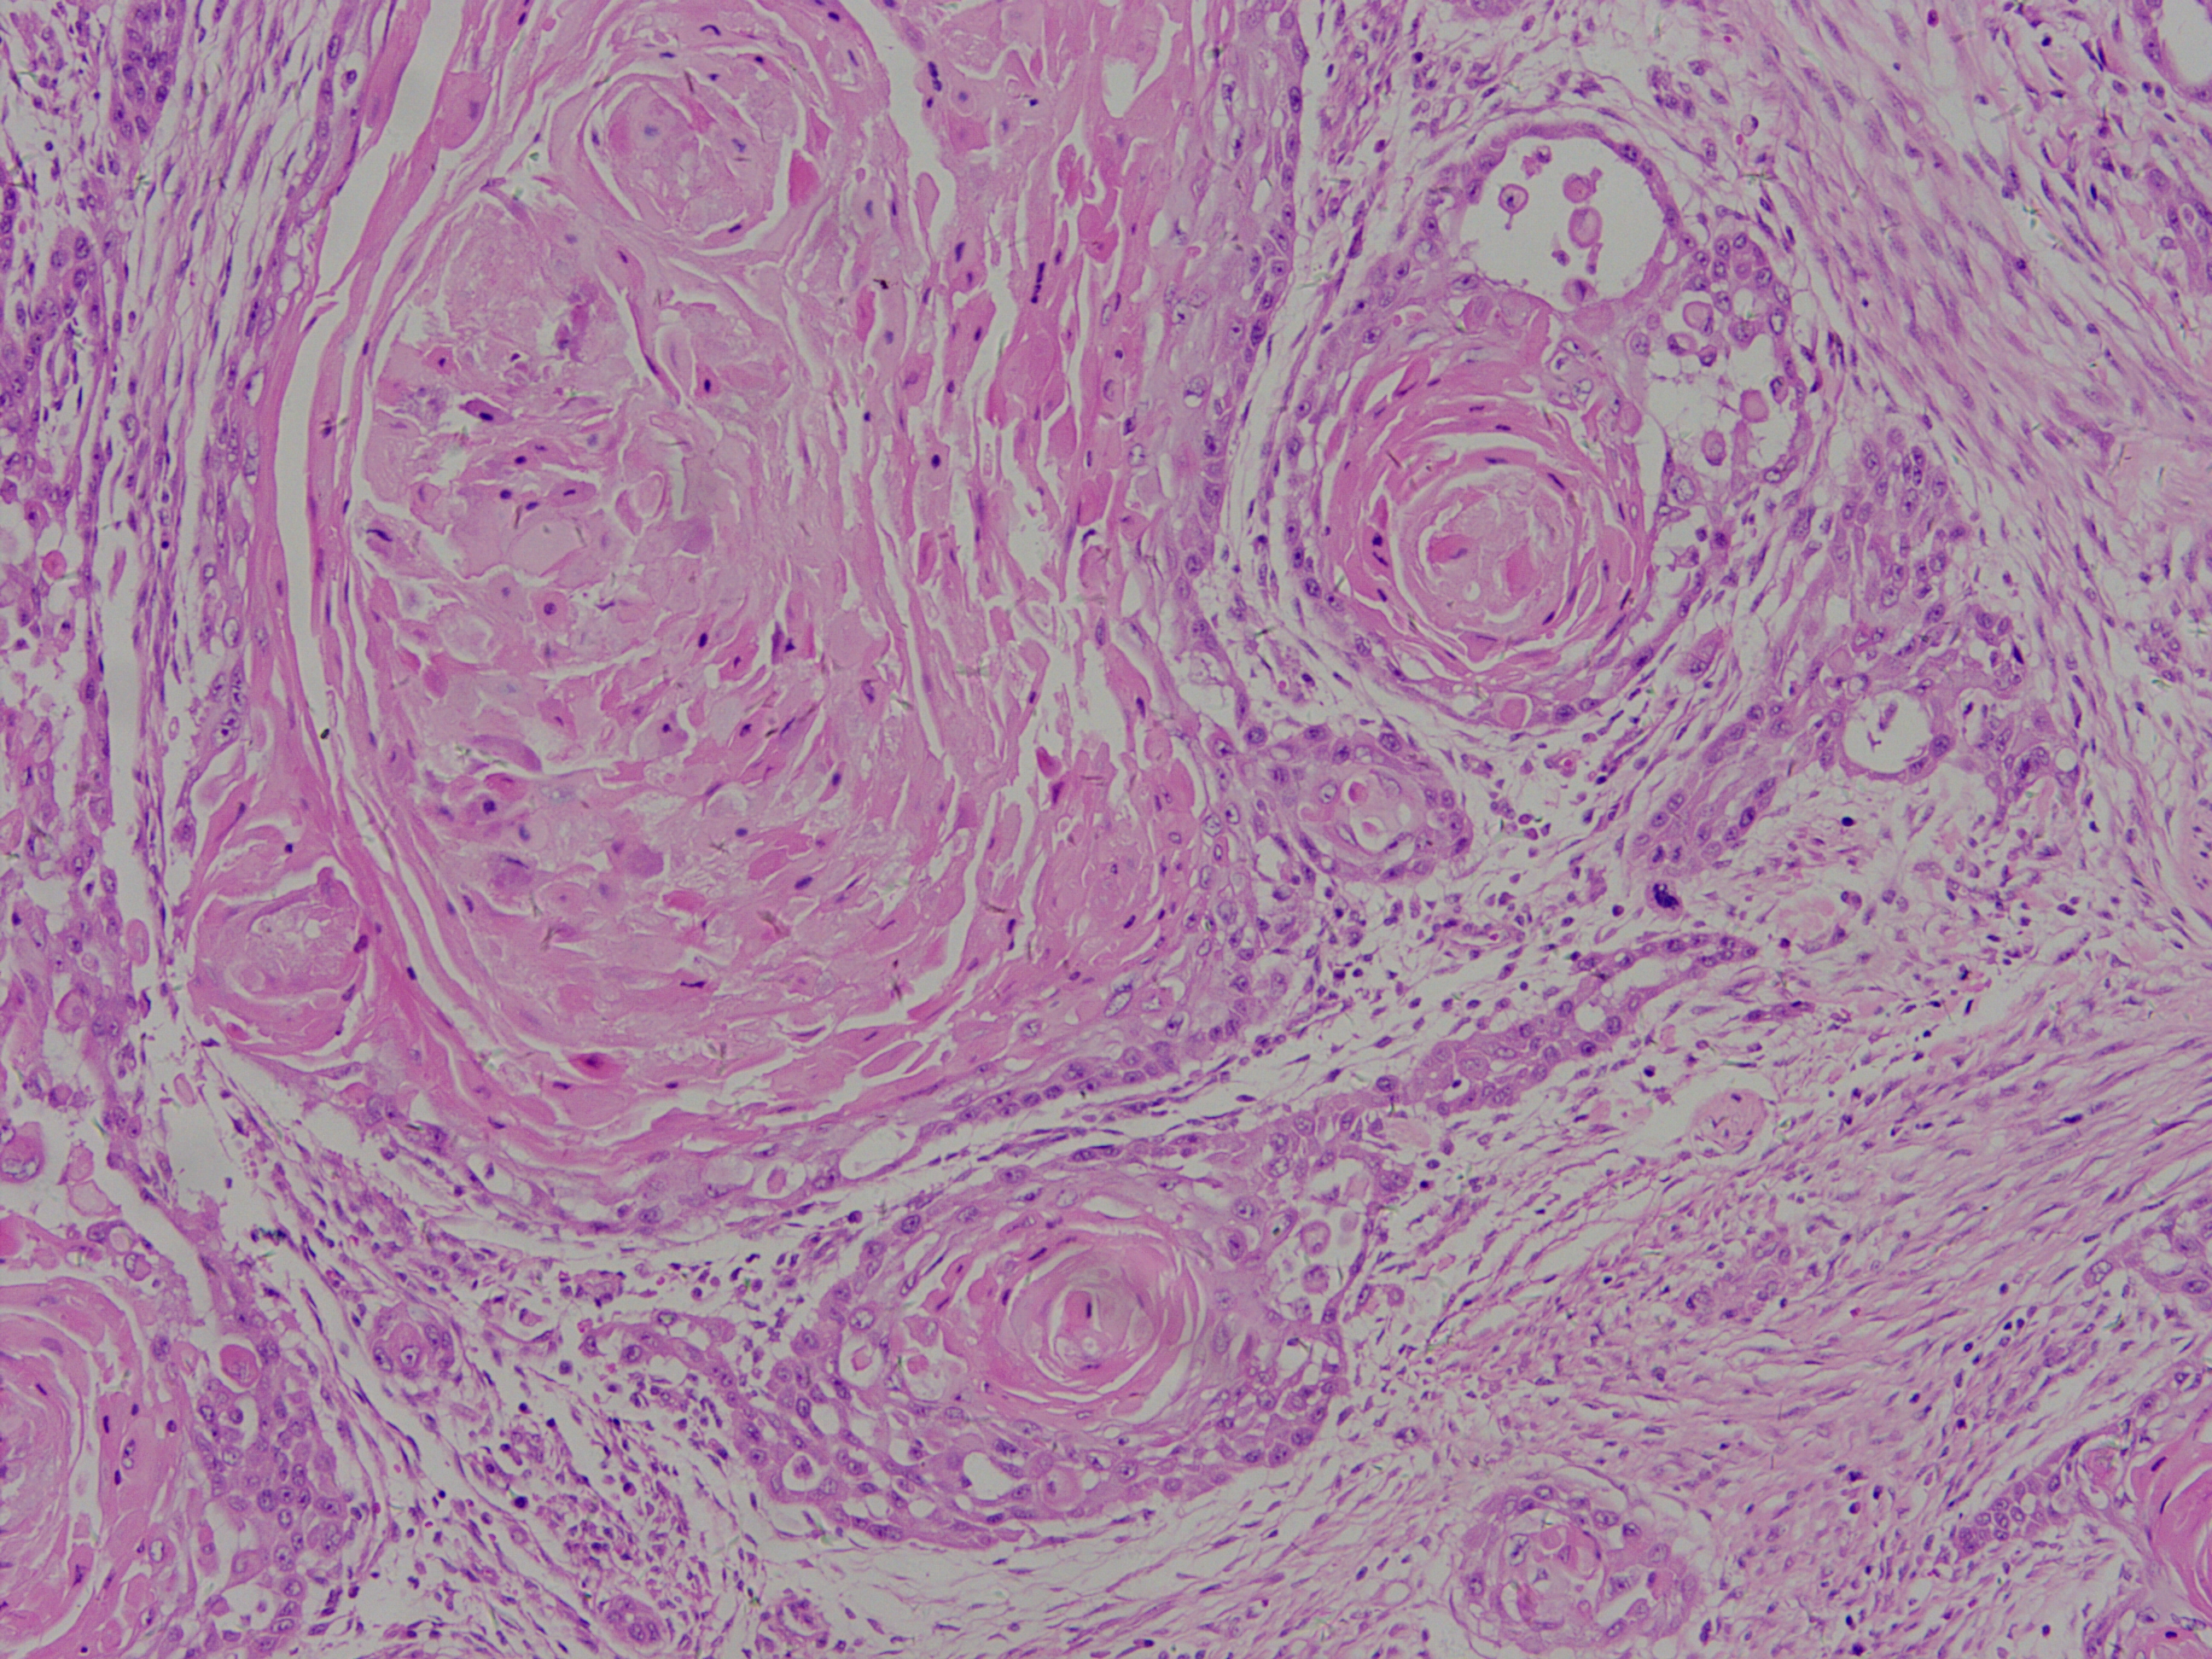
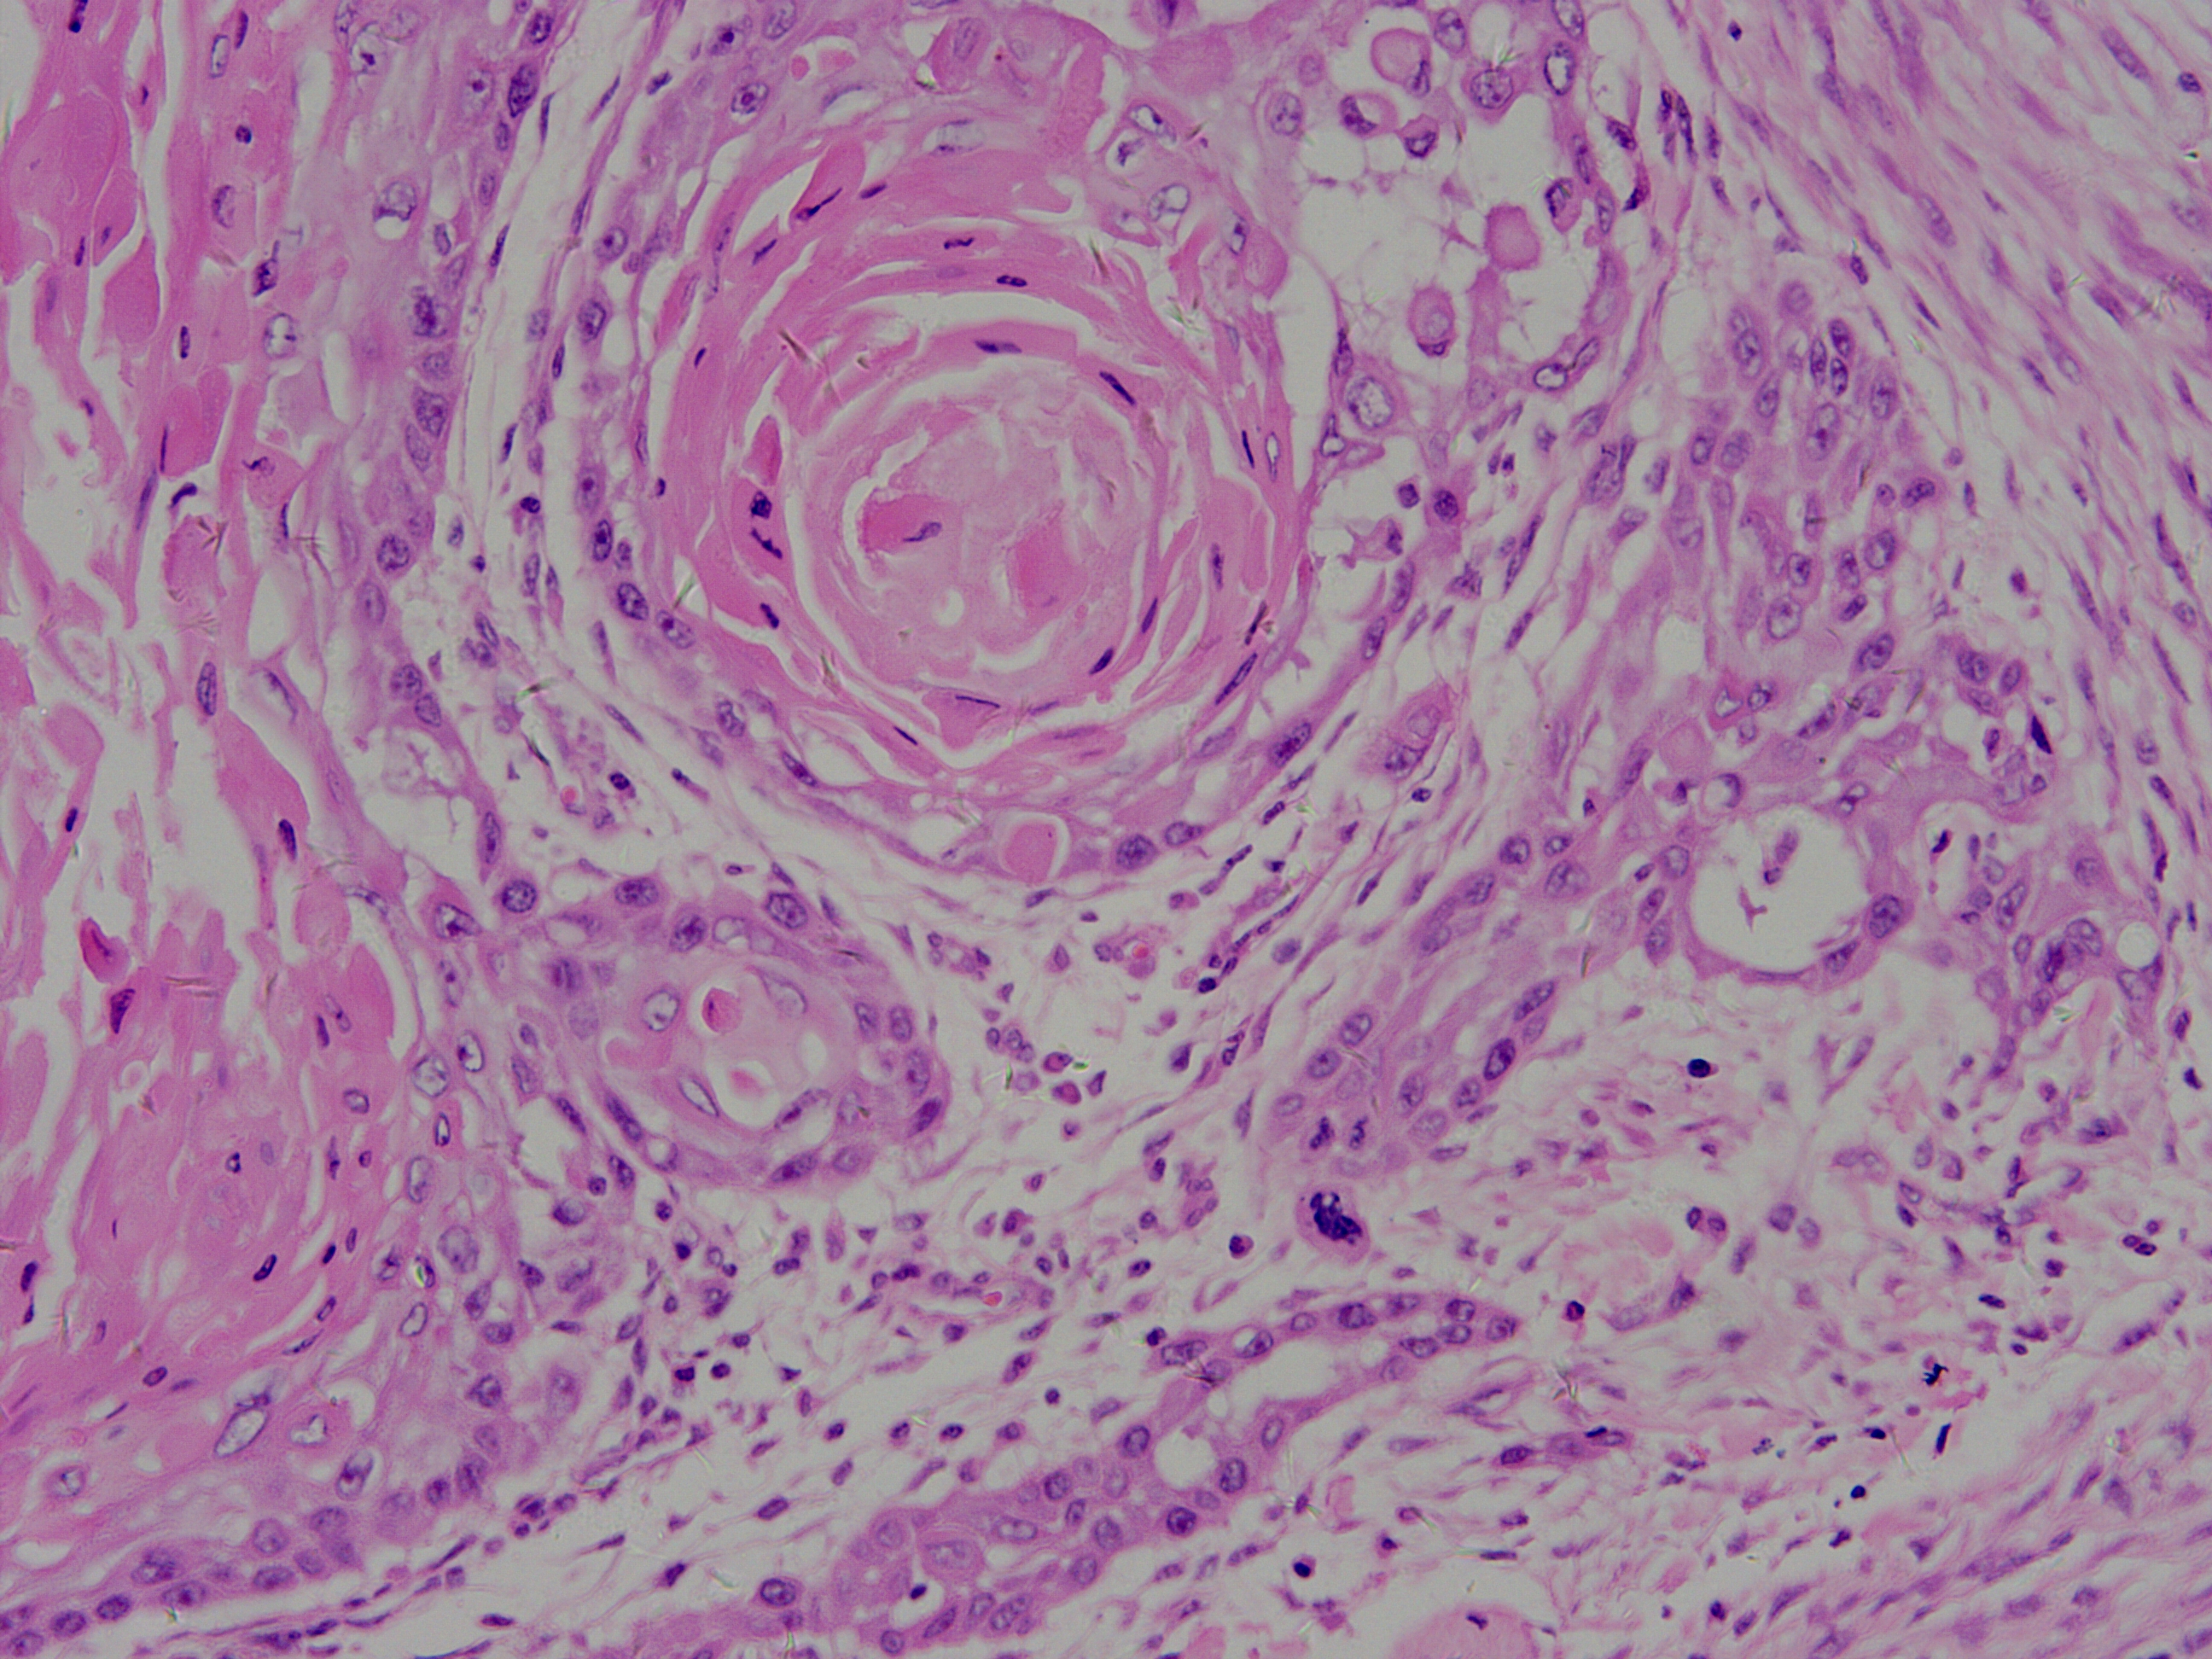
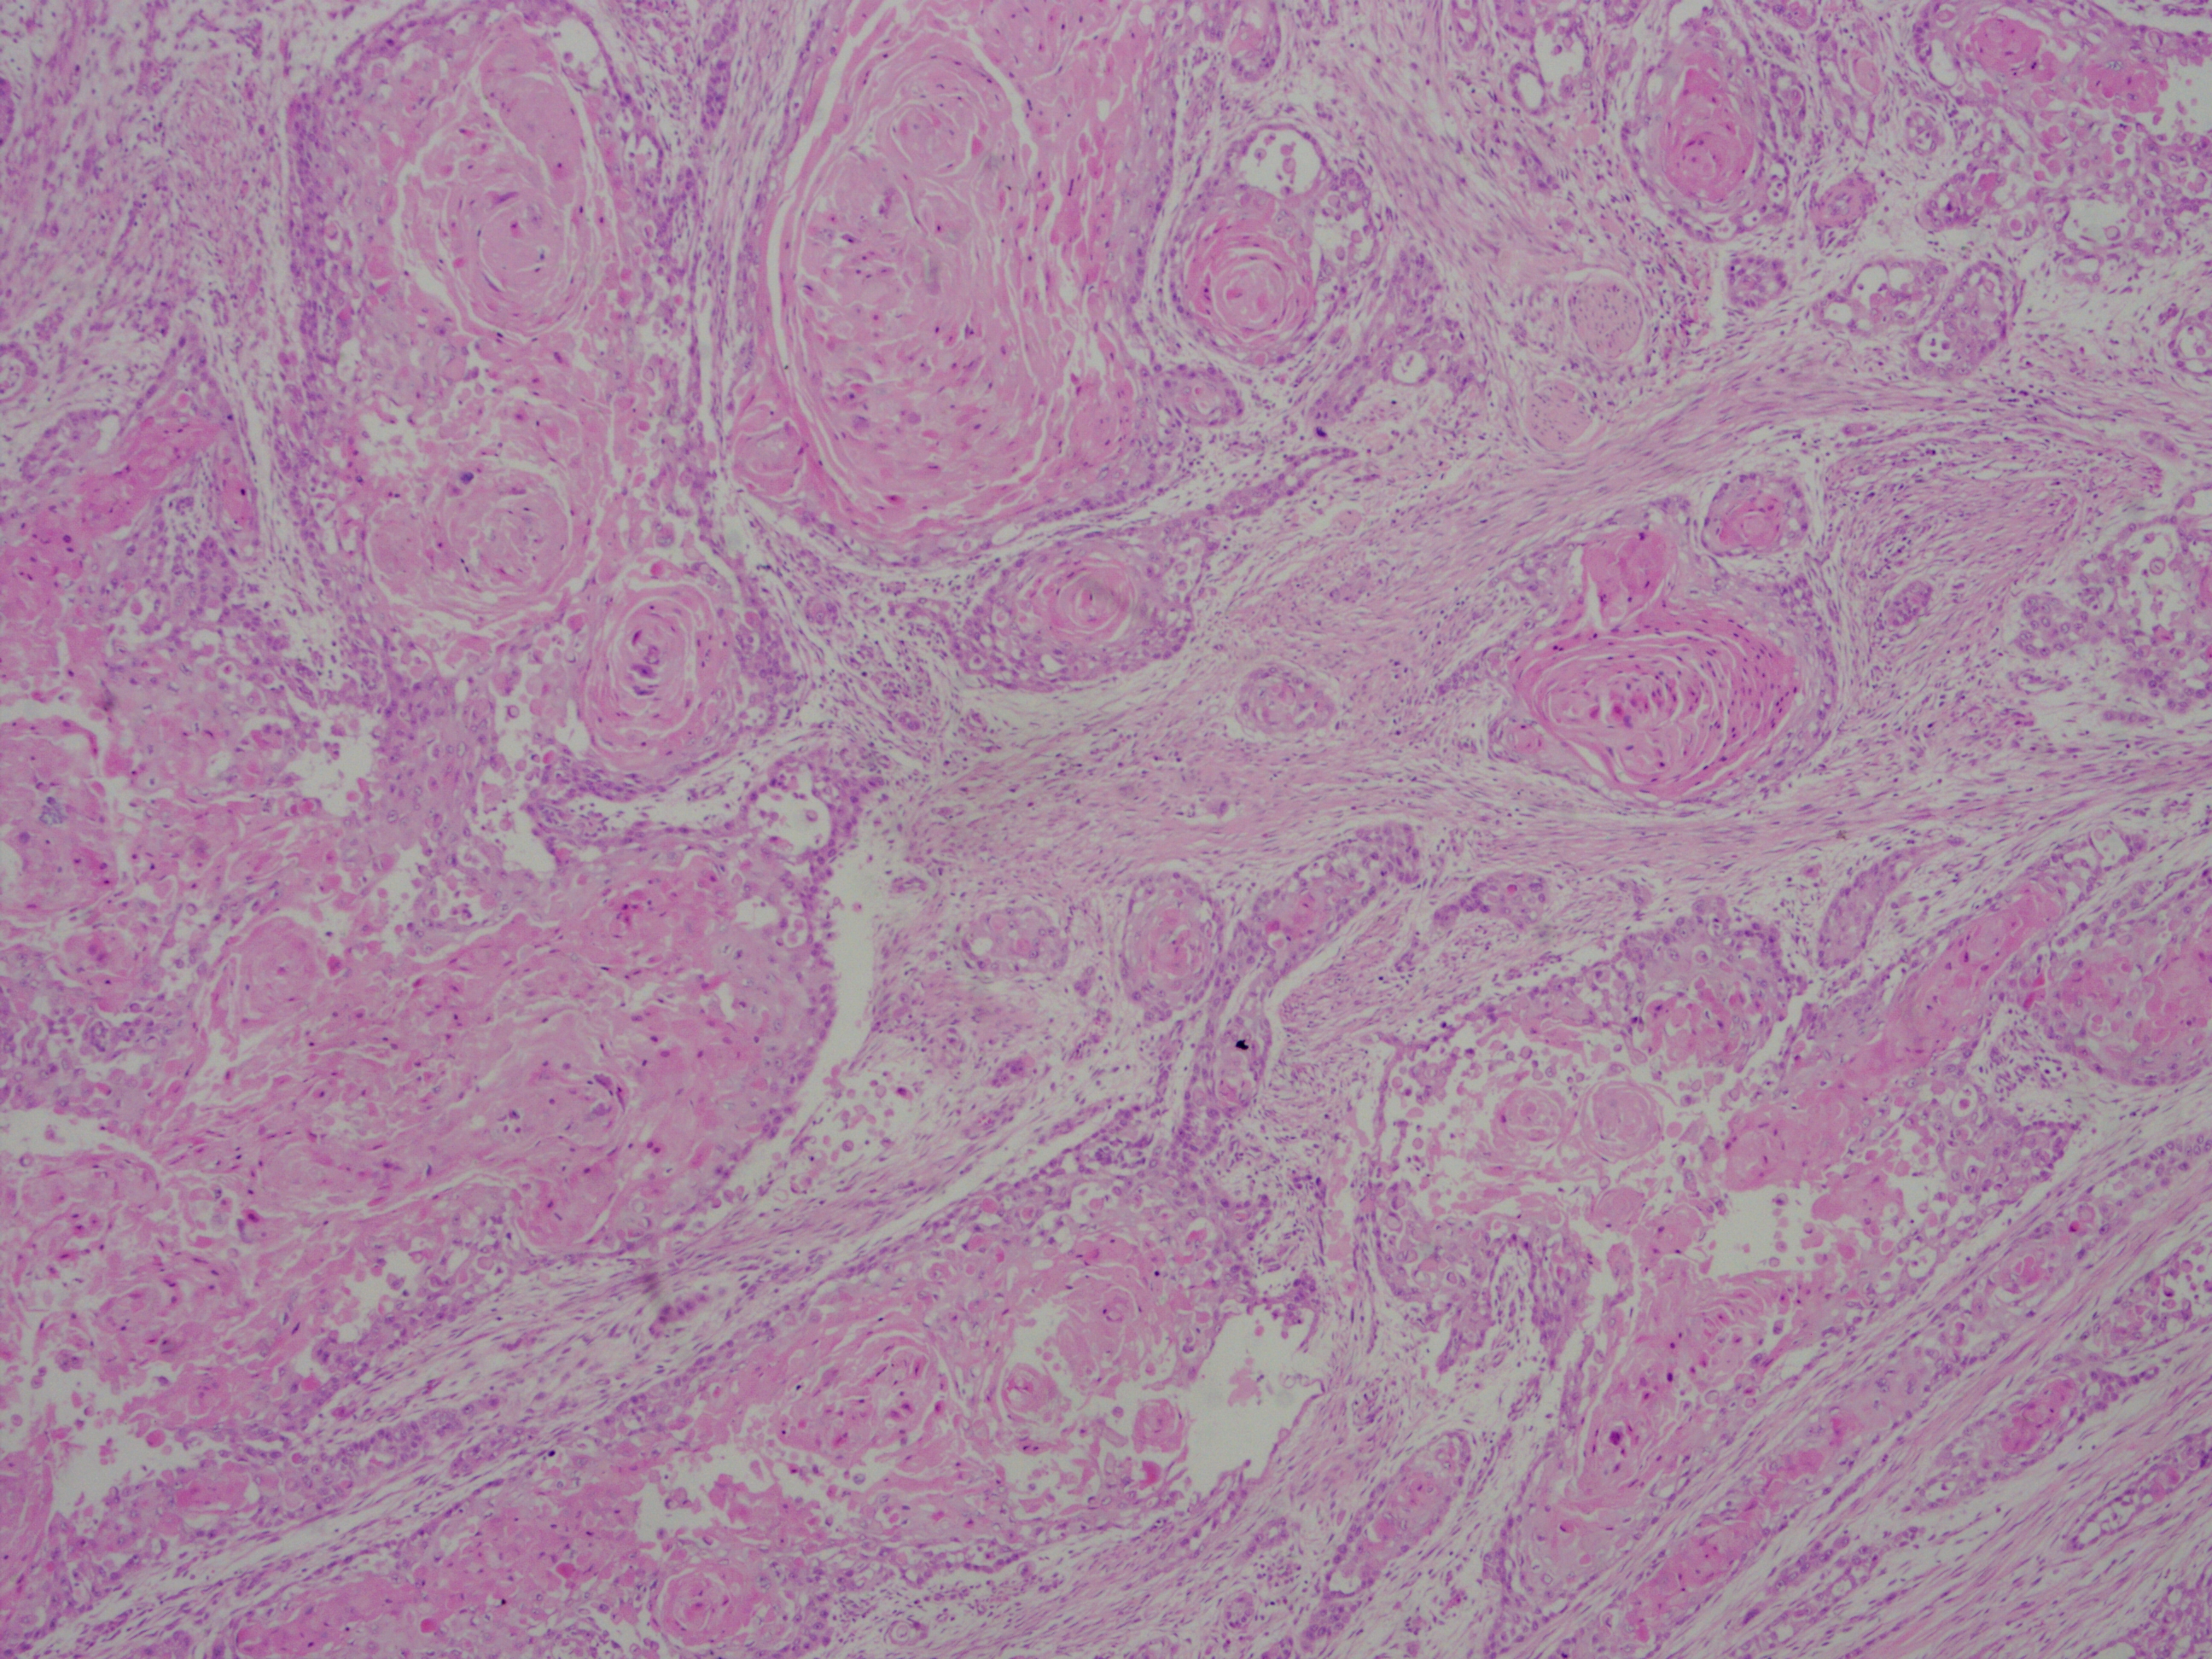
Hematoxylin and eosin section from the gingiva or jaw, with the lesion photographed through the microscope at ×100, ×200 and ×40, in that order.
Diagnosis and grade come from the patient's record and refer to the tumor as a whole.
The recorded diagnosis is well differentiated oral squamous cell carcinoma.